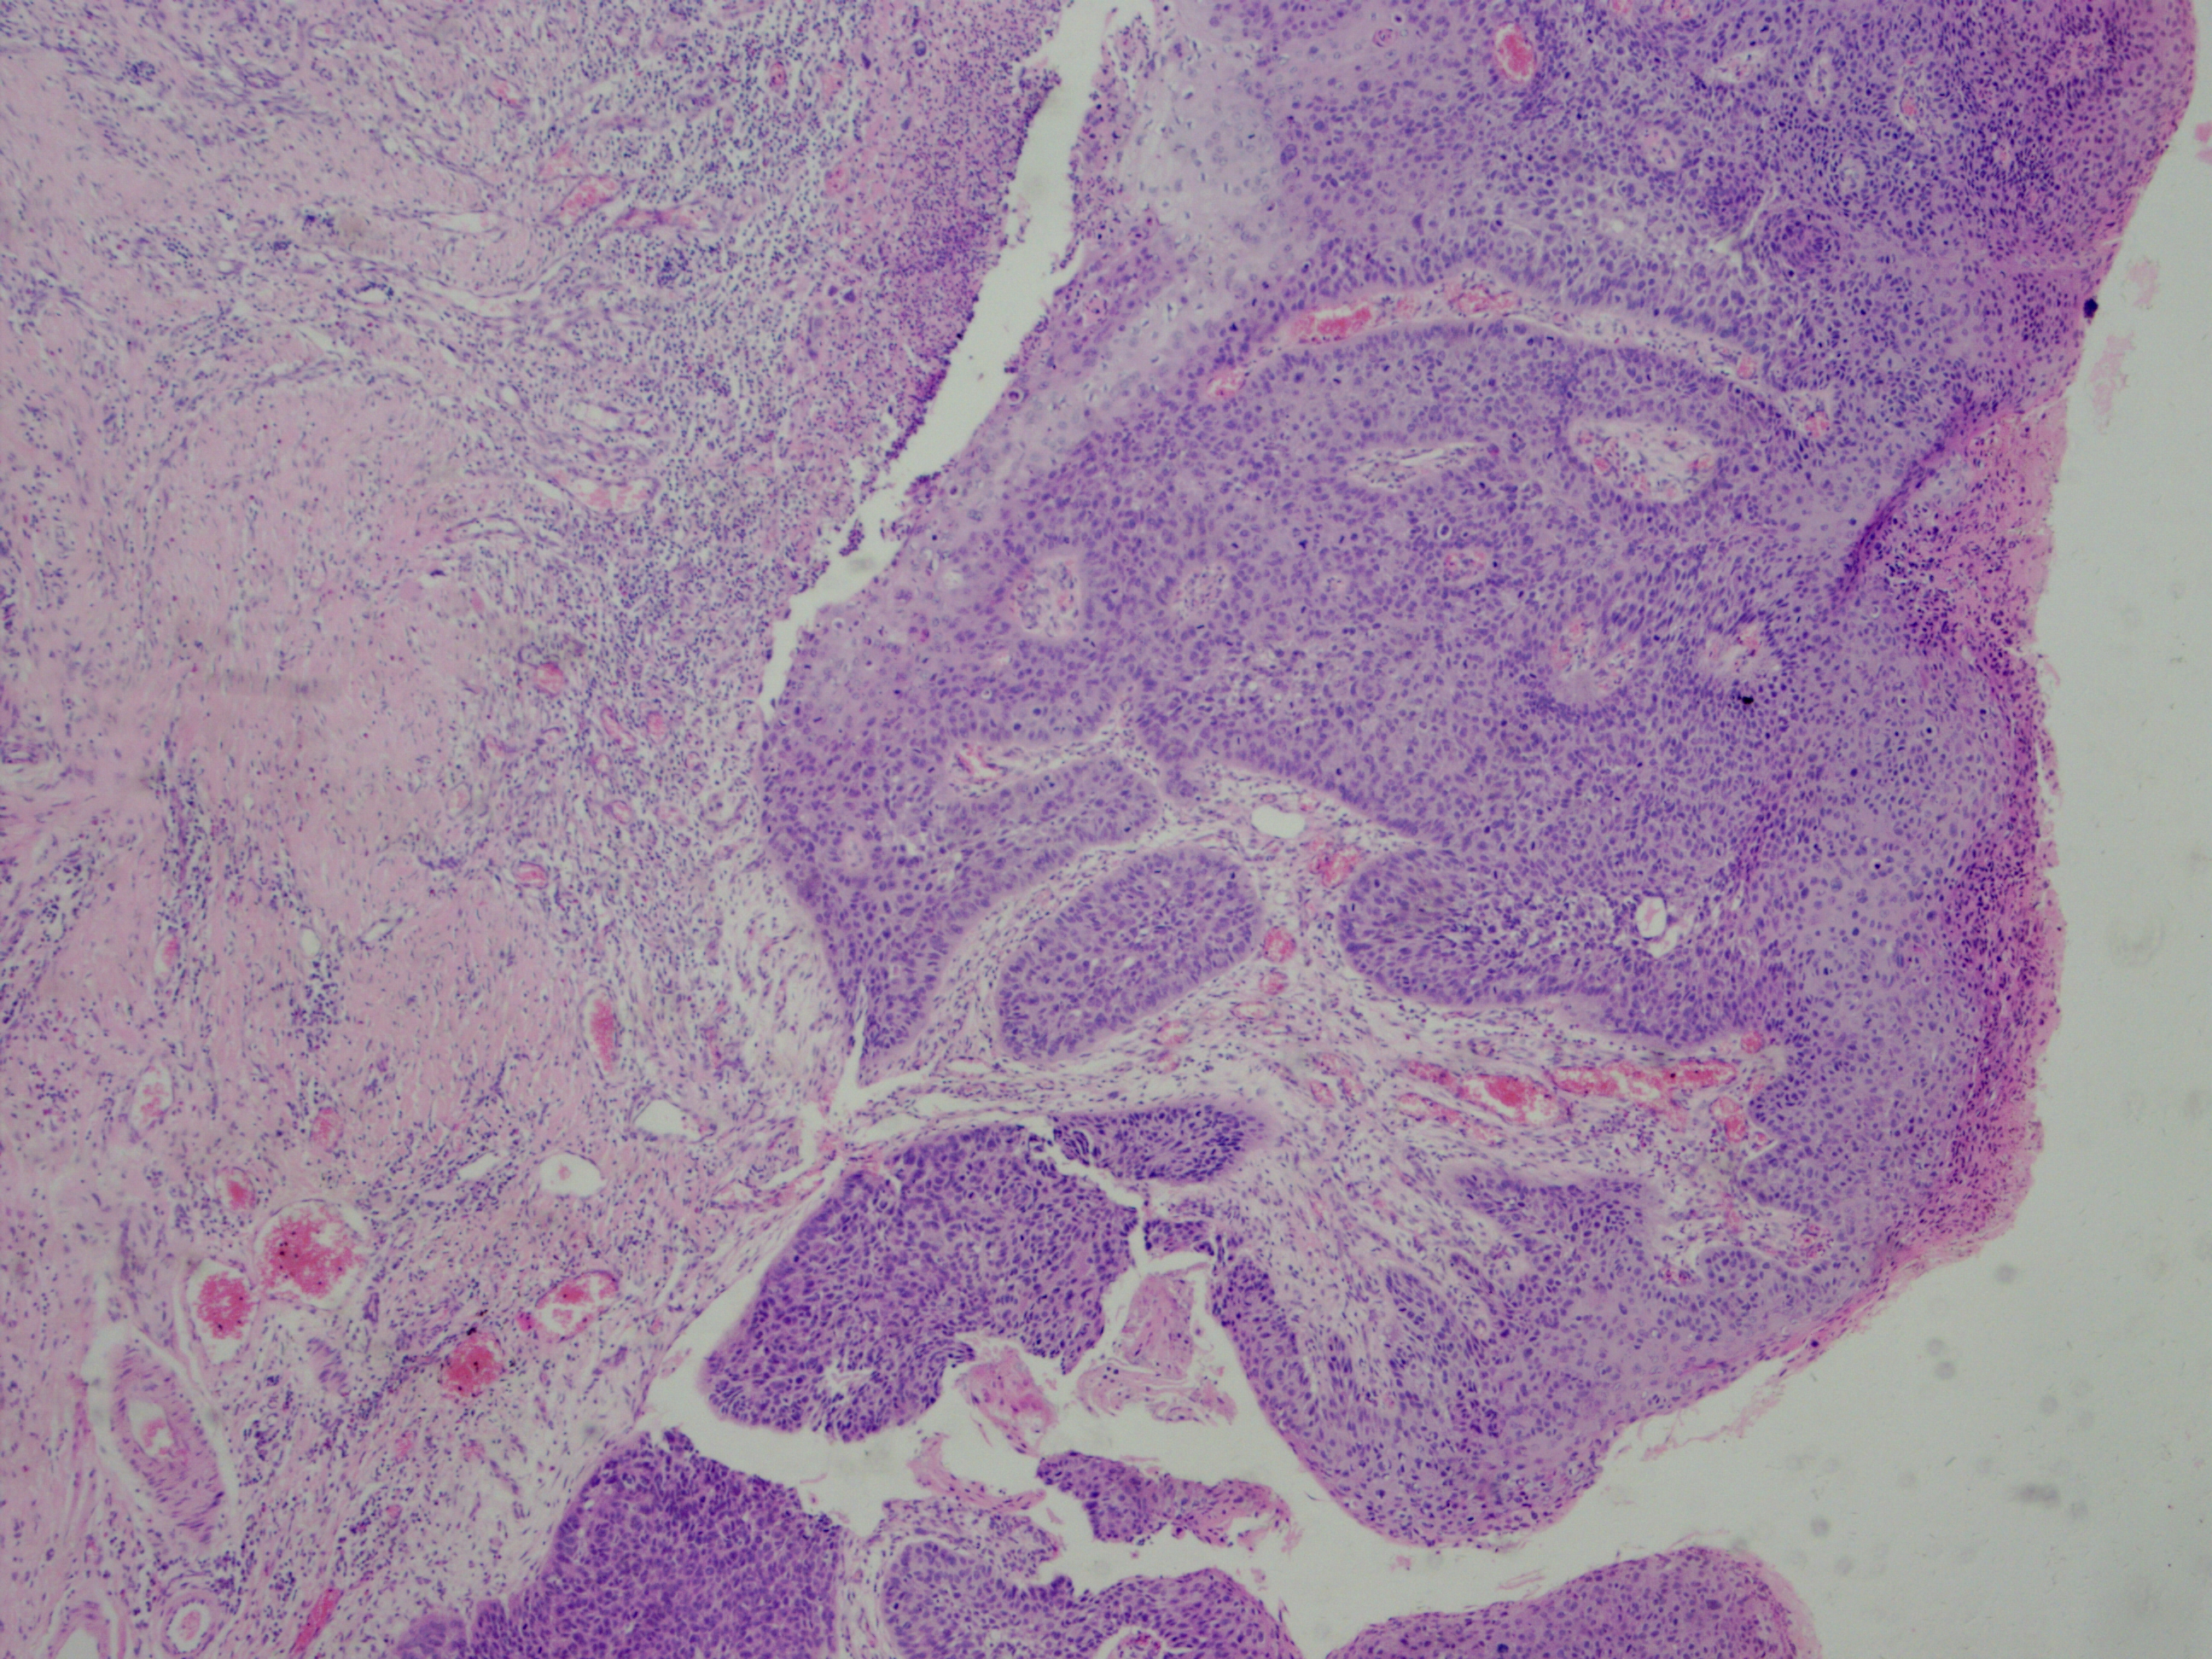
View 1: total magnification 40×.
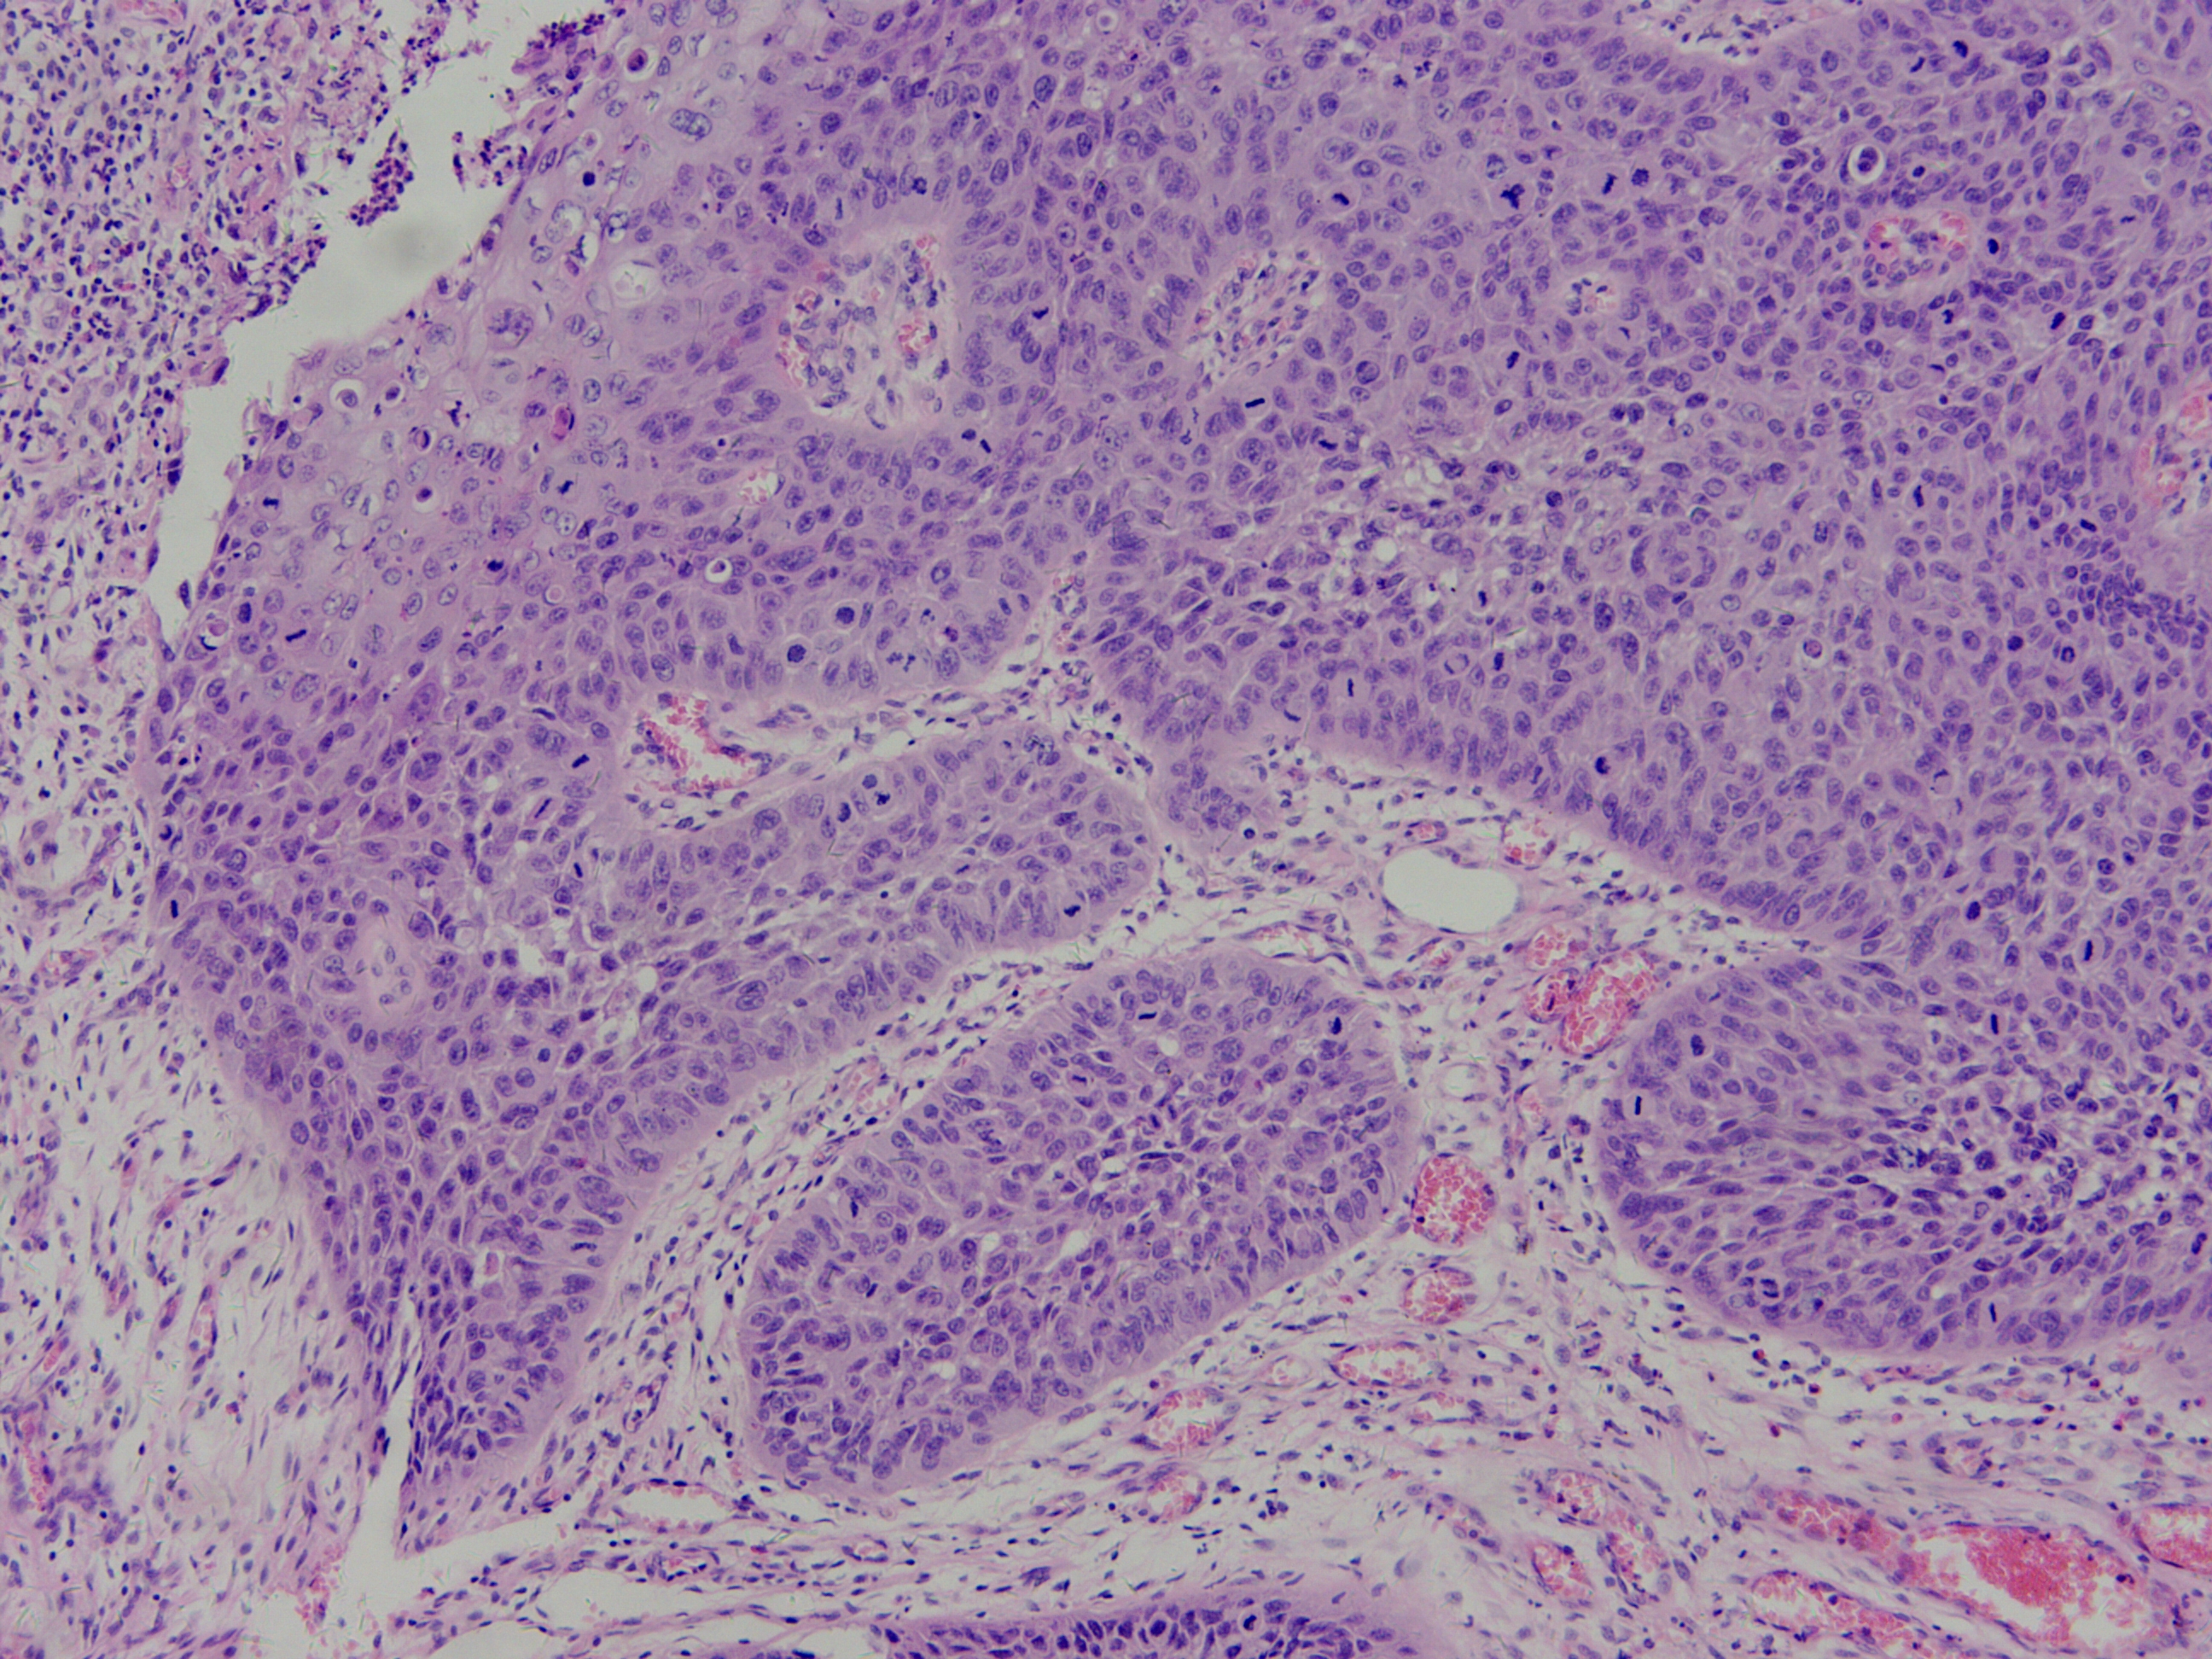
View 2: total magnification 100×.
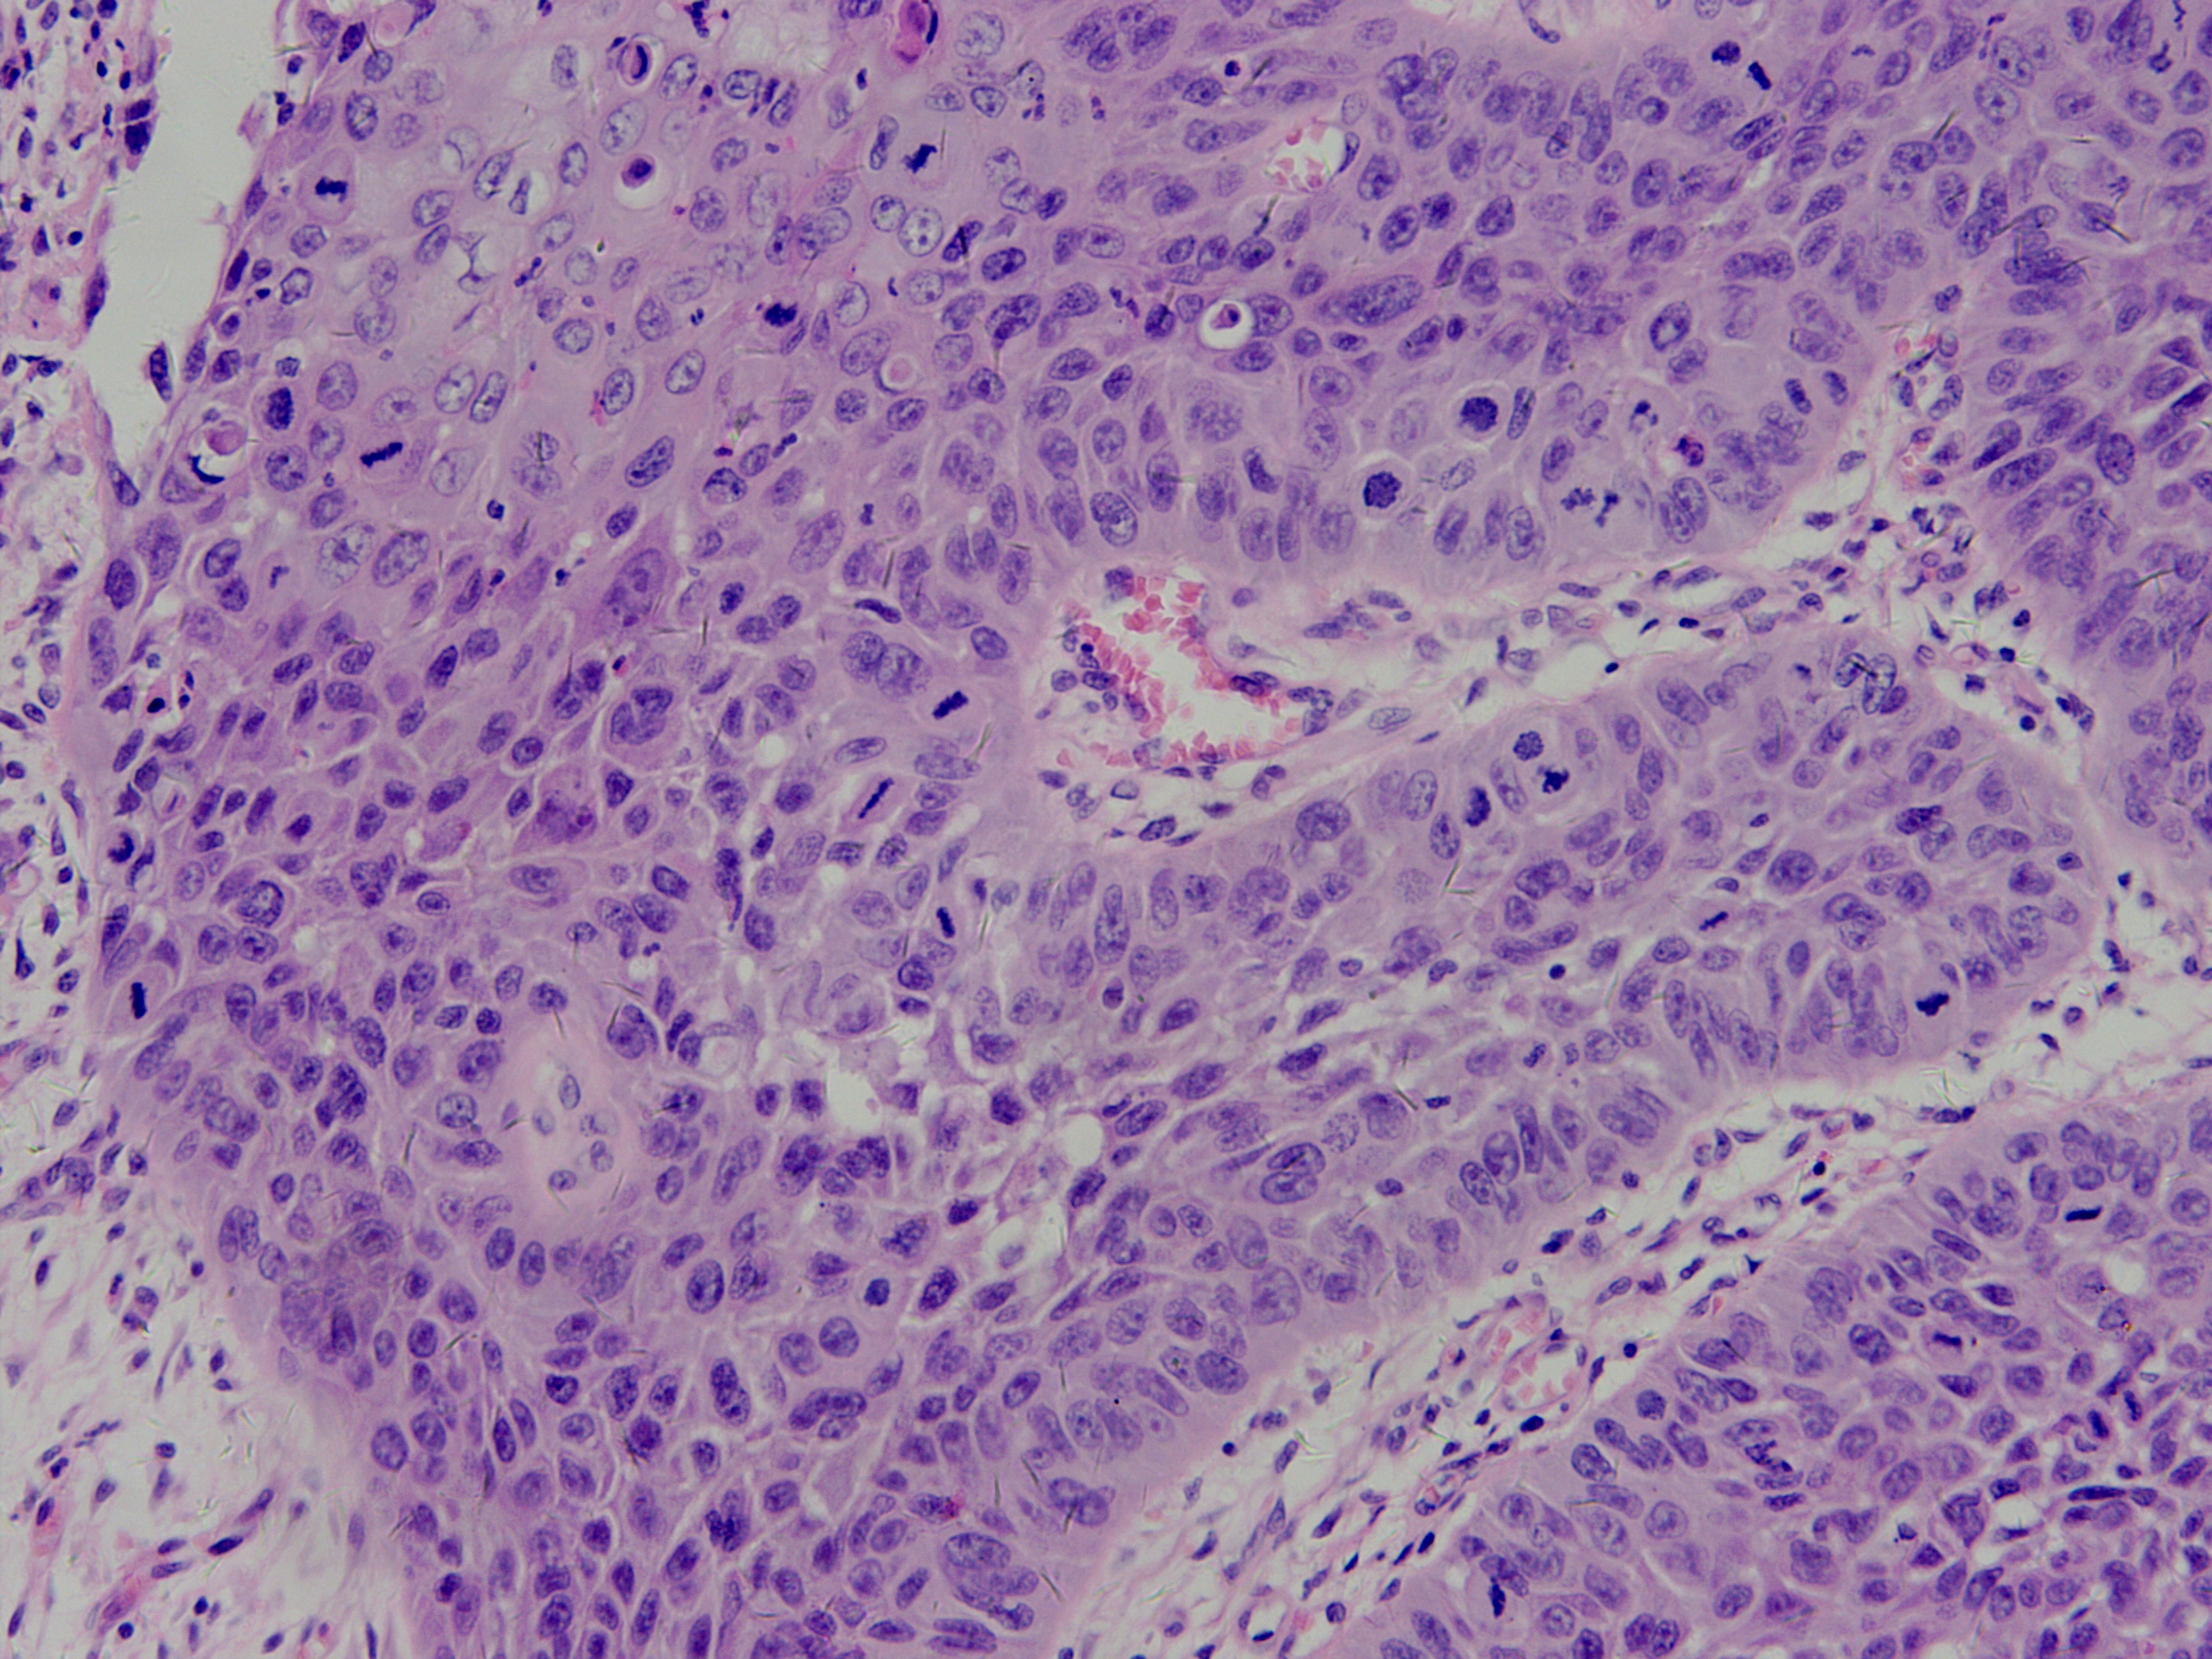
View 3: total magnification 200×.
H&E-stained tissue from a patient who had surgery for a lesion of the tongue. The photos show the tumor core.
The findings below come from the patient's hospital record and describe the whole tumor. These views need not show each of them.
The recorded diagnosis is well differentiated oral squamous cell carcinoma. The record does not list vascular invasion, perineural invasion or regional lymph node metastasis. The resection margin was recorded as clear of tumor.